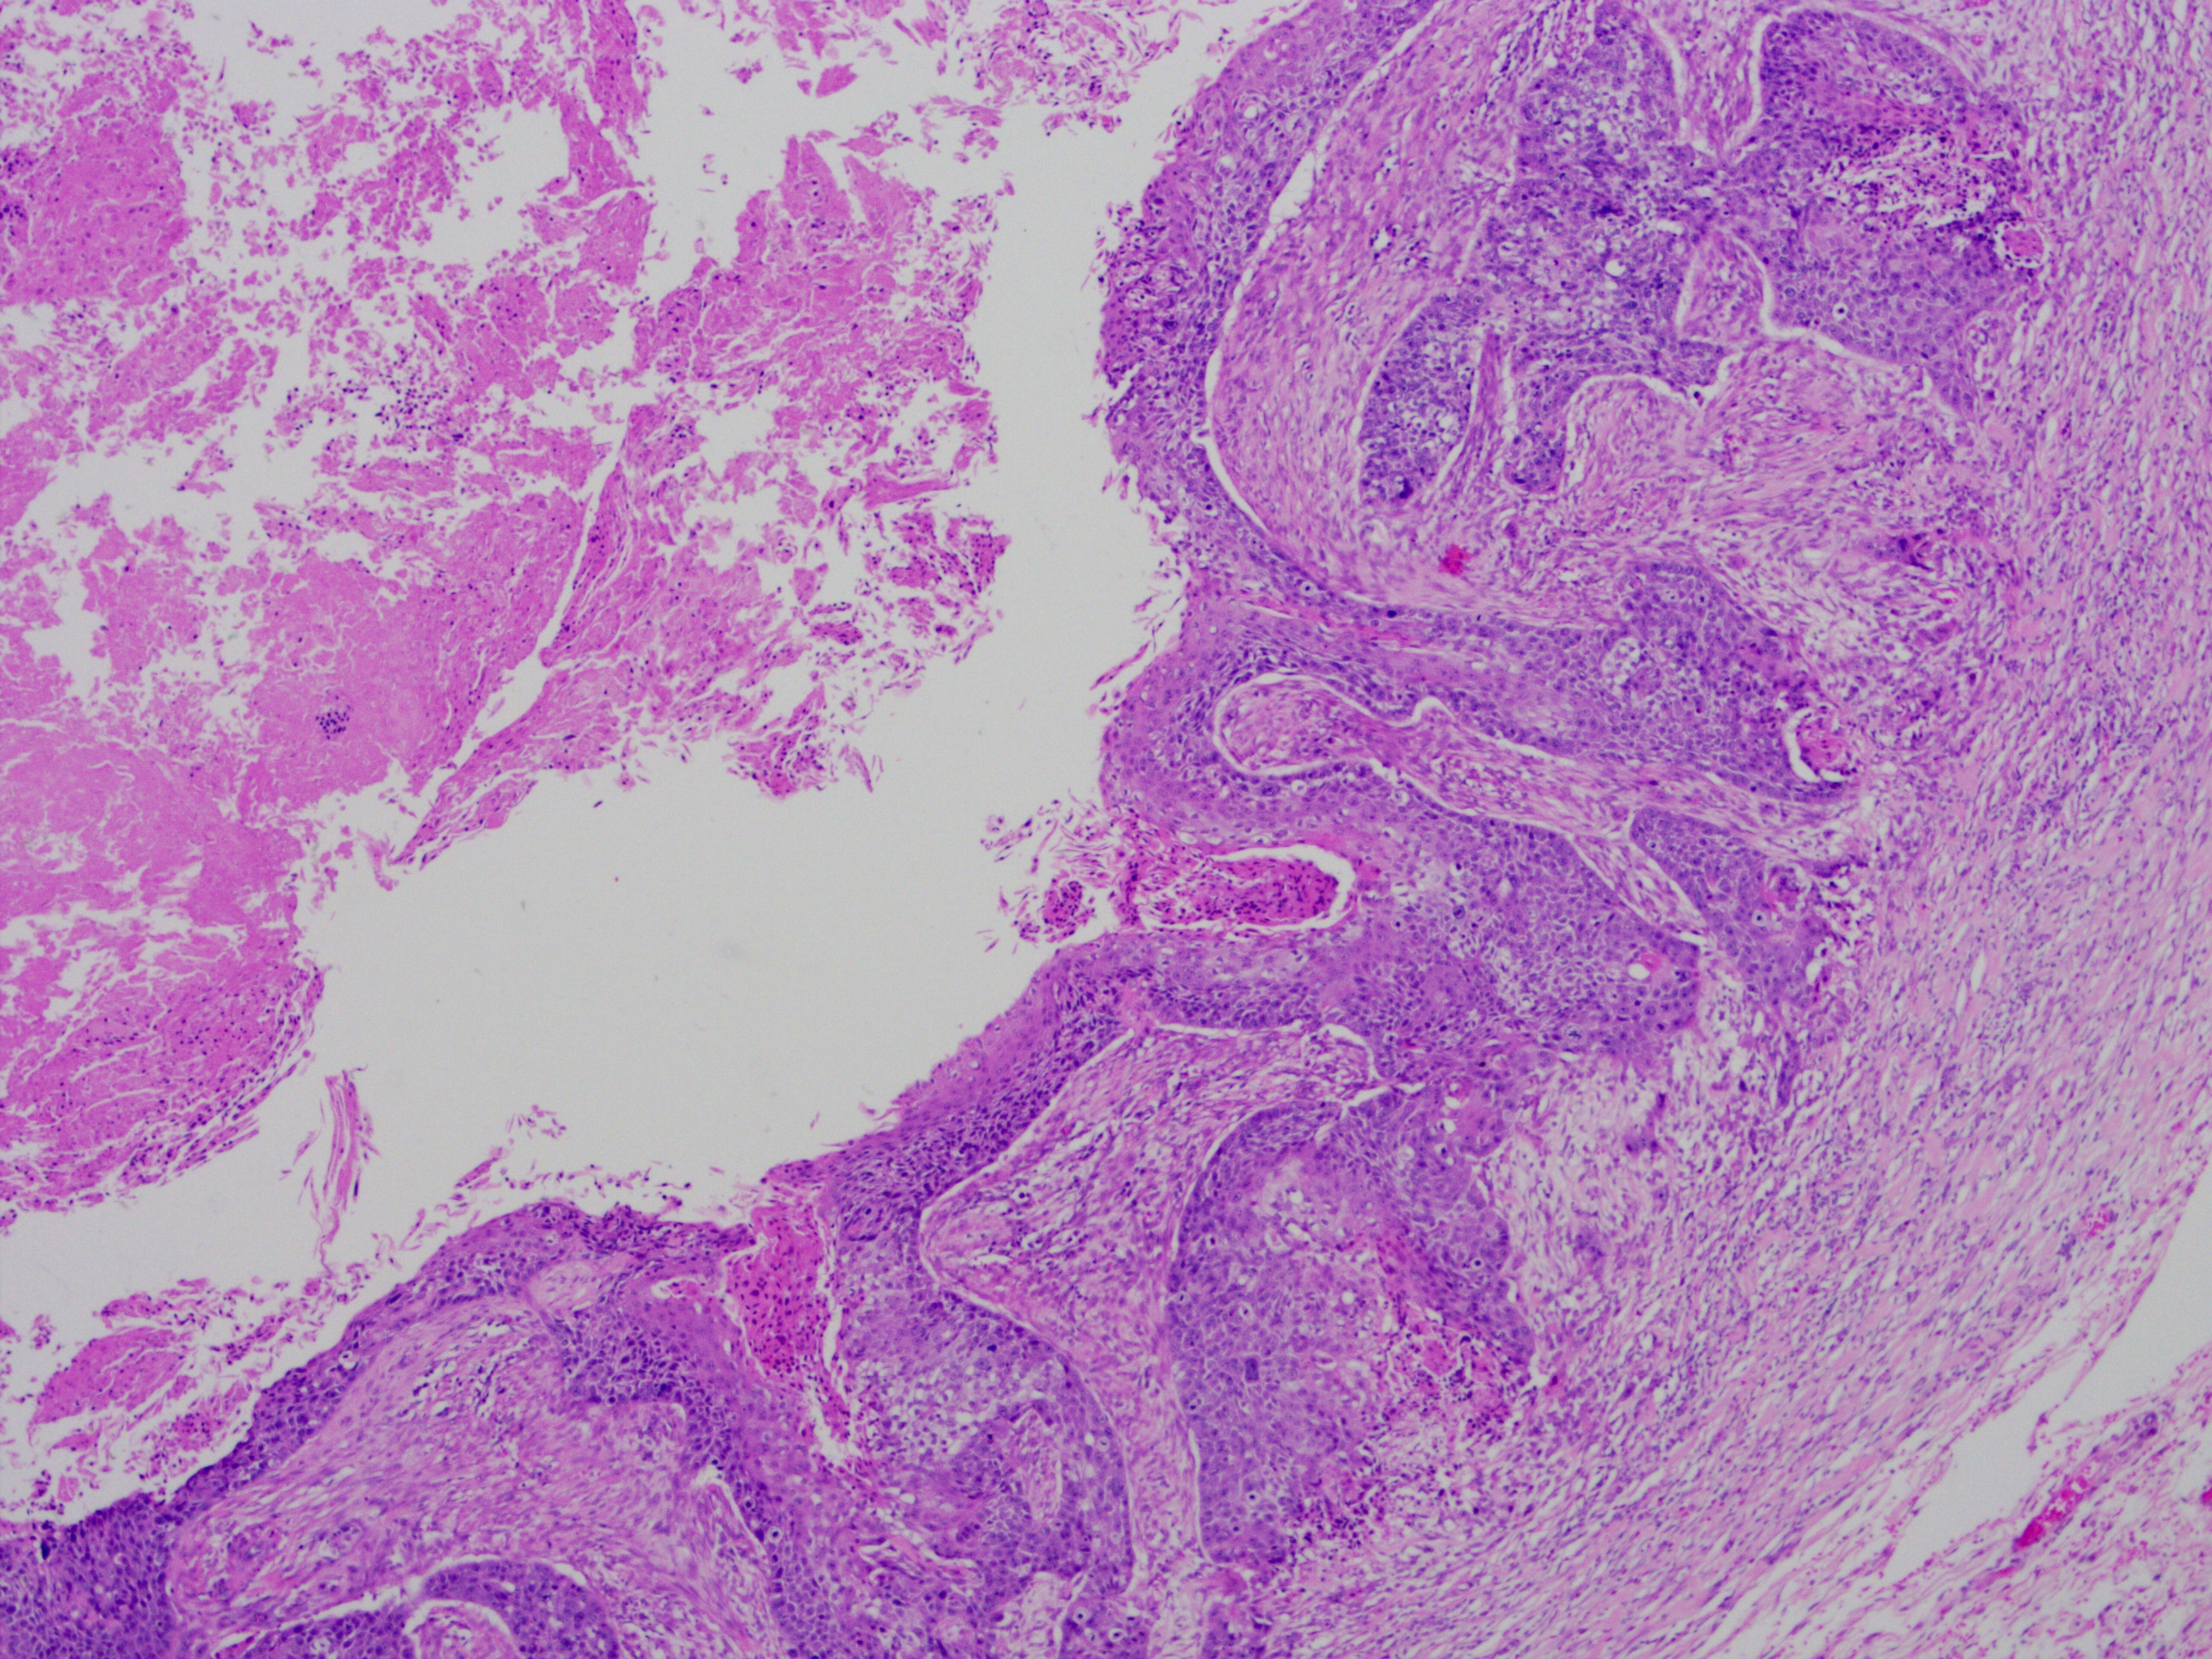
Image 1: H&E stain, original magnification x40.
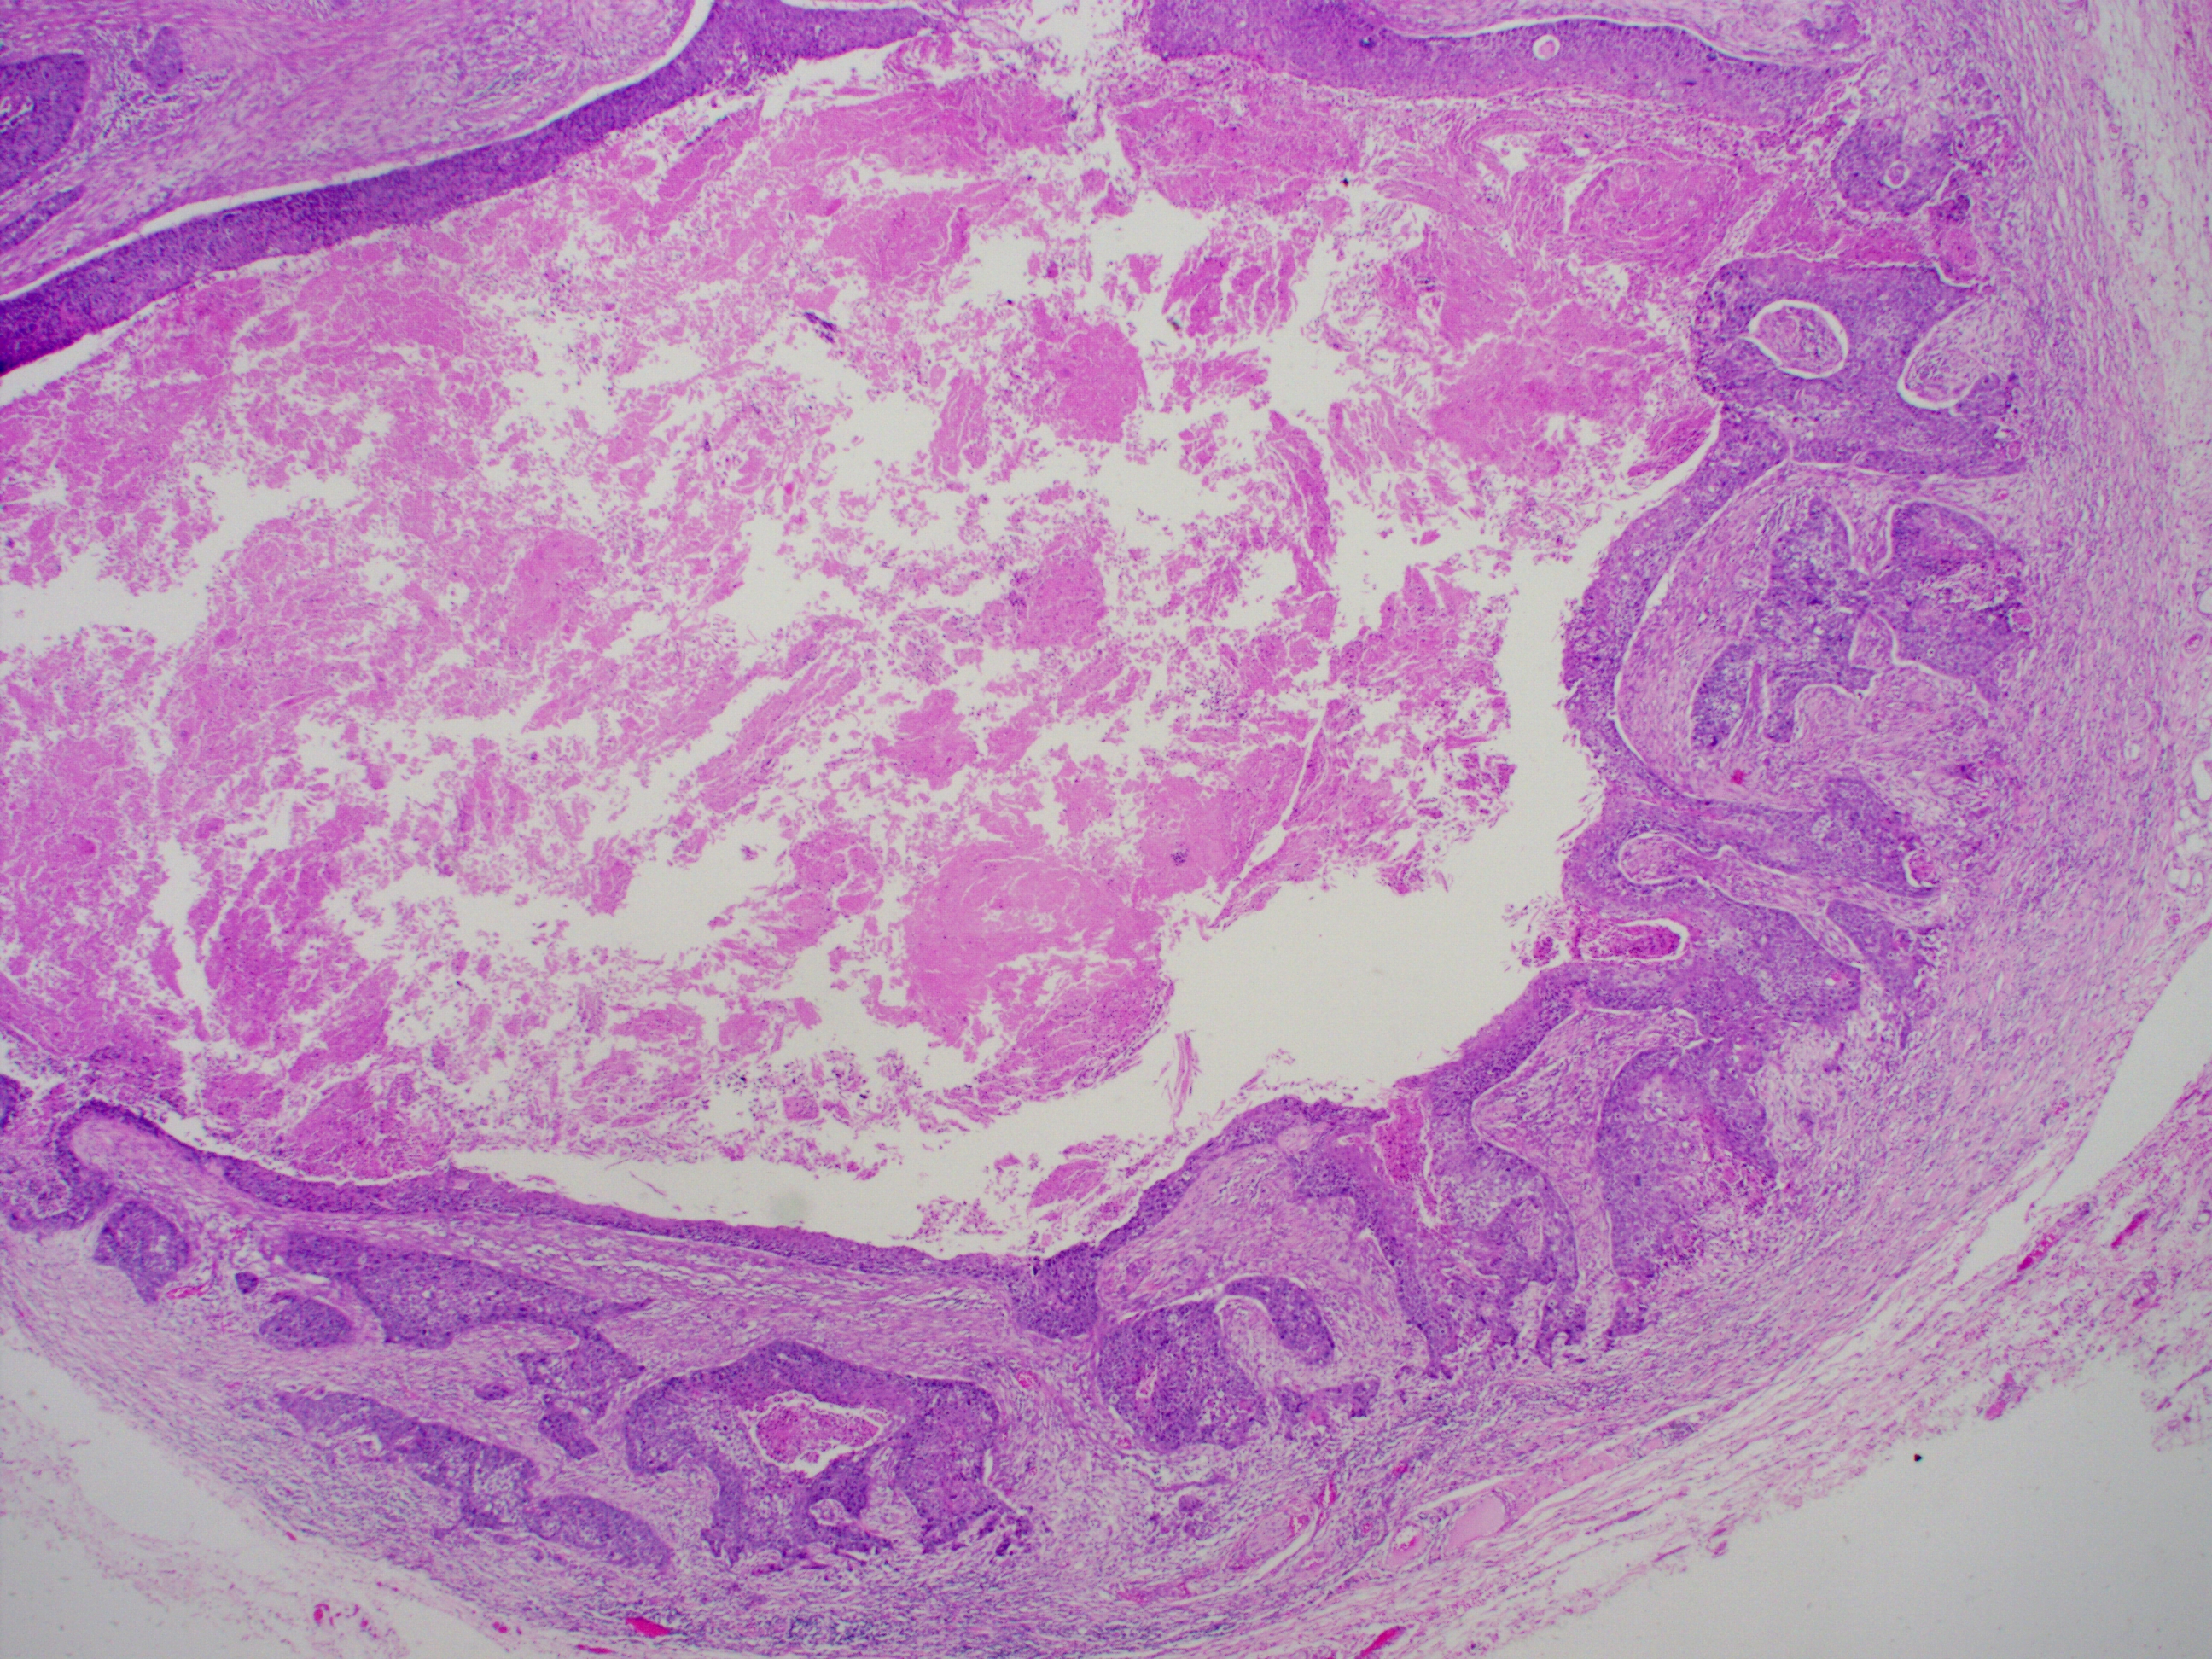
Image 2: H&E stain, original magnification x20.
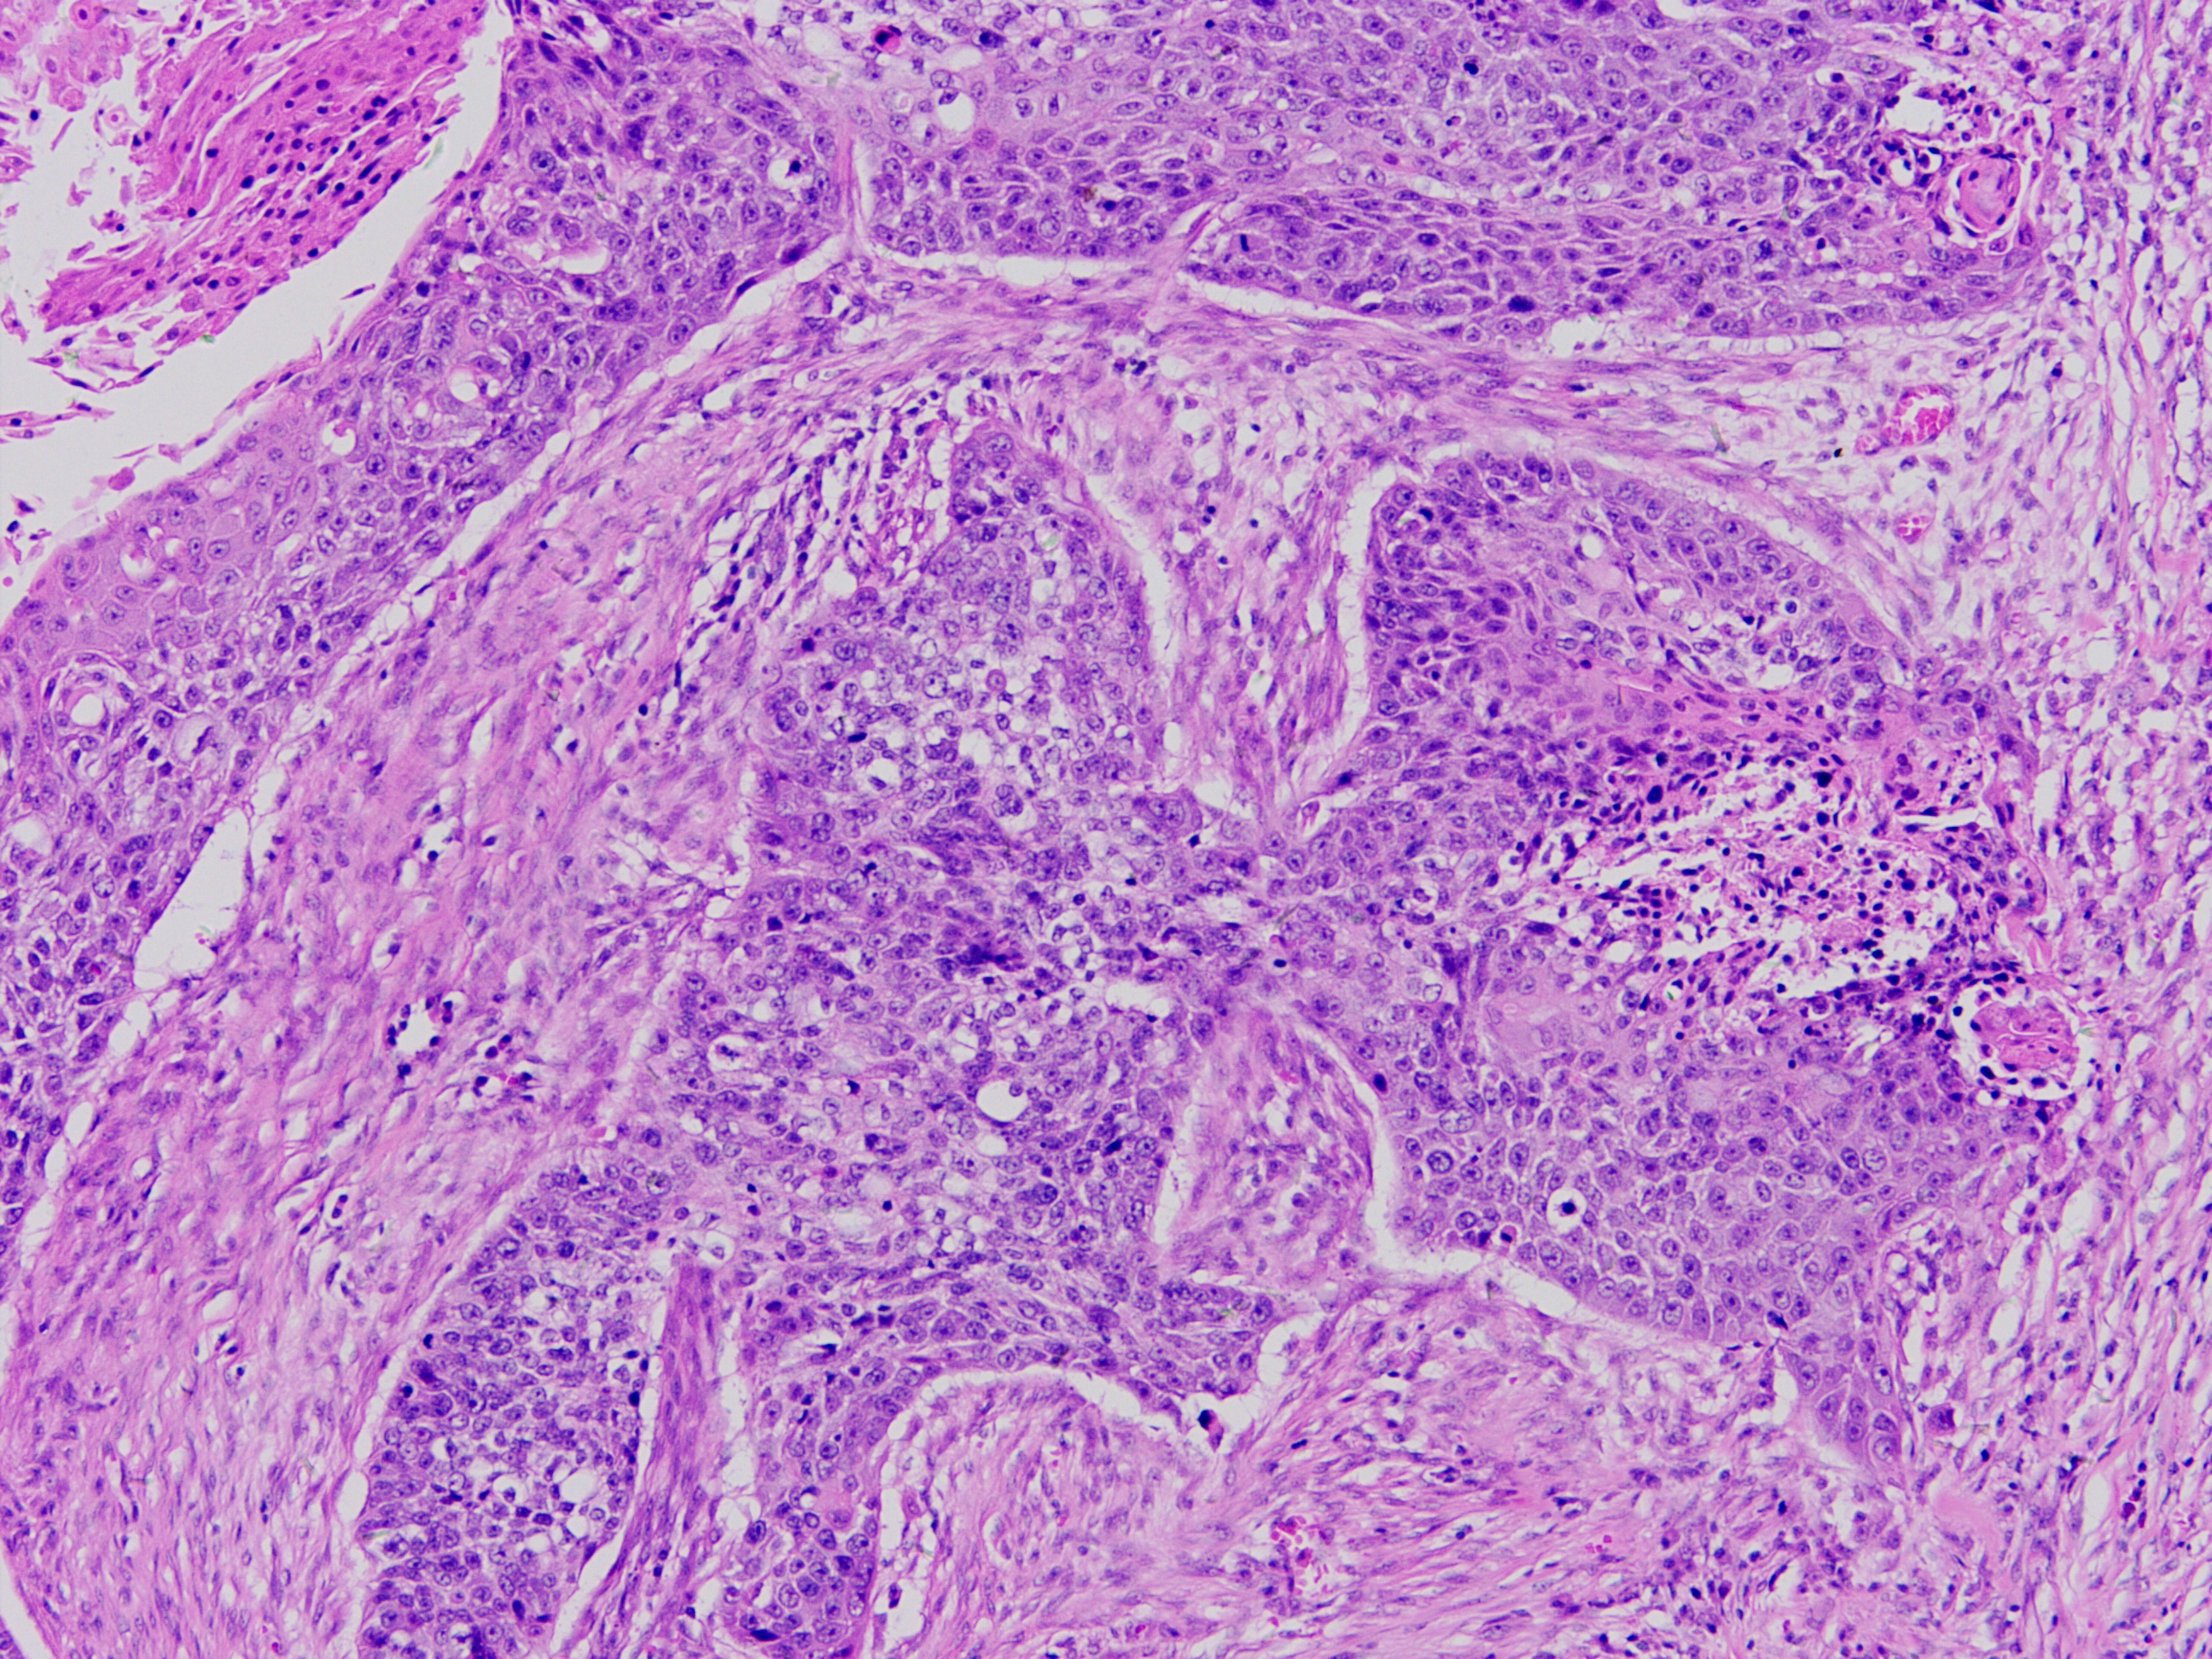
Image 3: H&E stain, original magnification x100.
Histology of a lesion of the tongue (H&E). The pathologist photographed the tumor core.
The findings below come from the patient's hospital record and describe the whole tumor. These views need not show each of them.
The recorded diagnosis is well differentiated oral squamous cell carcinoma. No evidence of vascular invasion, perineural invasion (PNI) or lymph node metastasis is recorded. The record gives the surgical margin as negative.